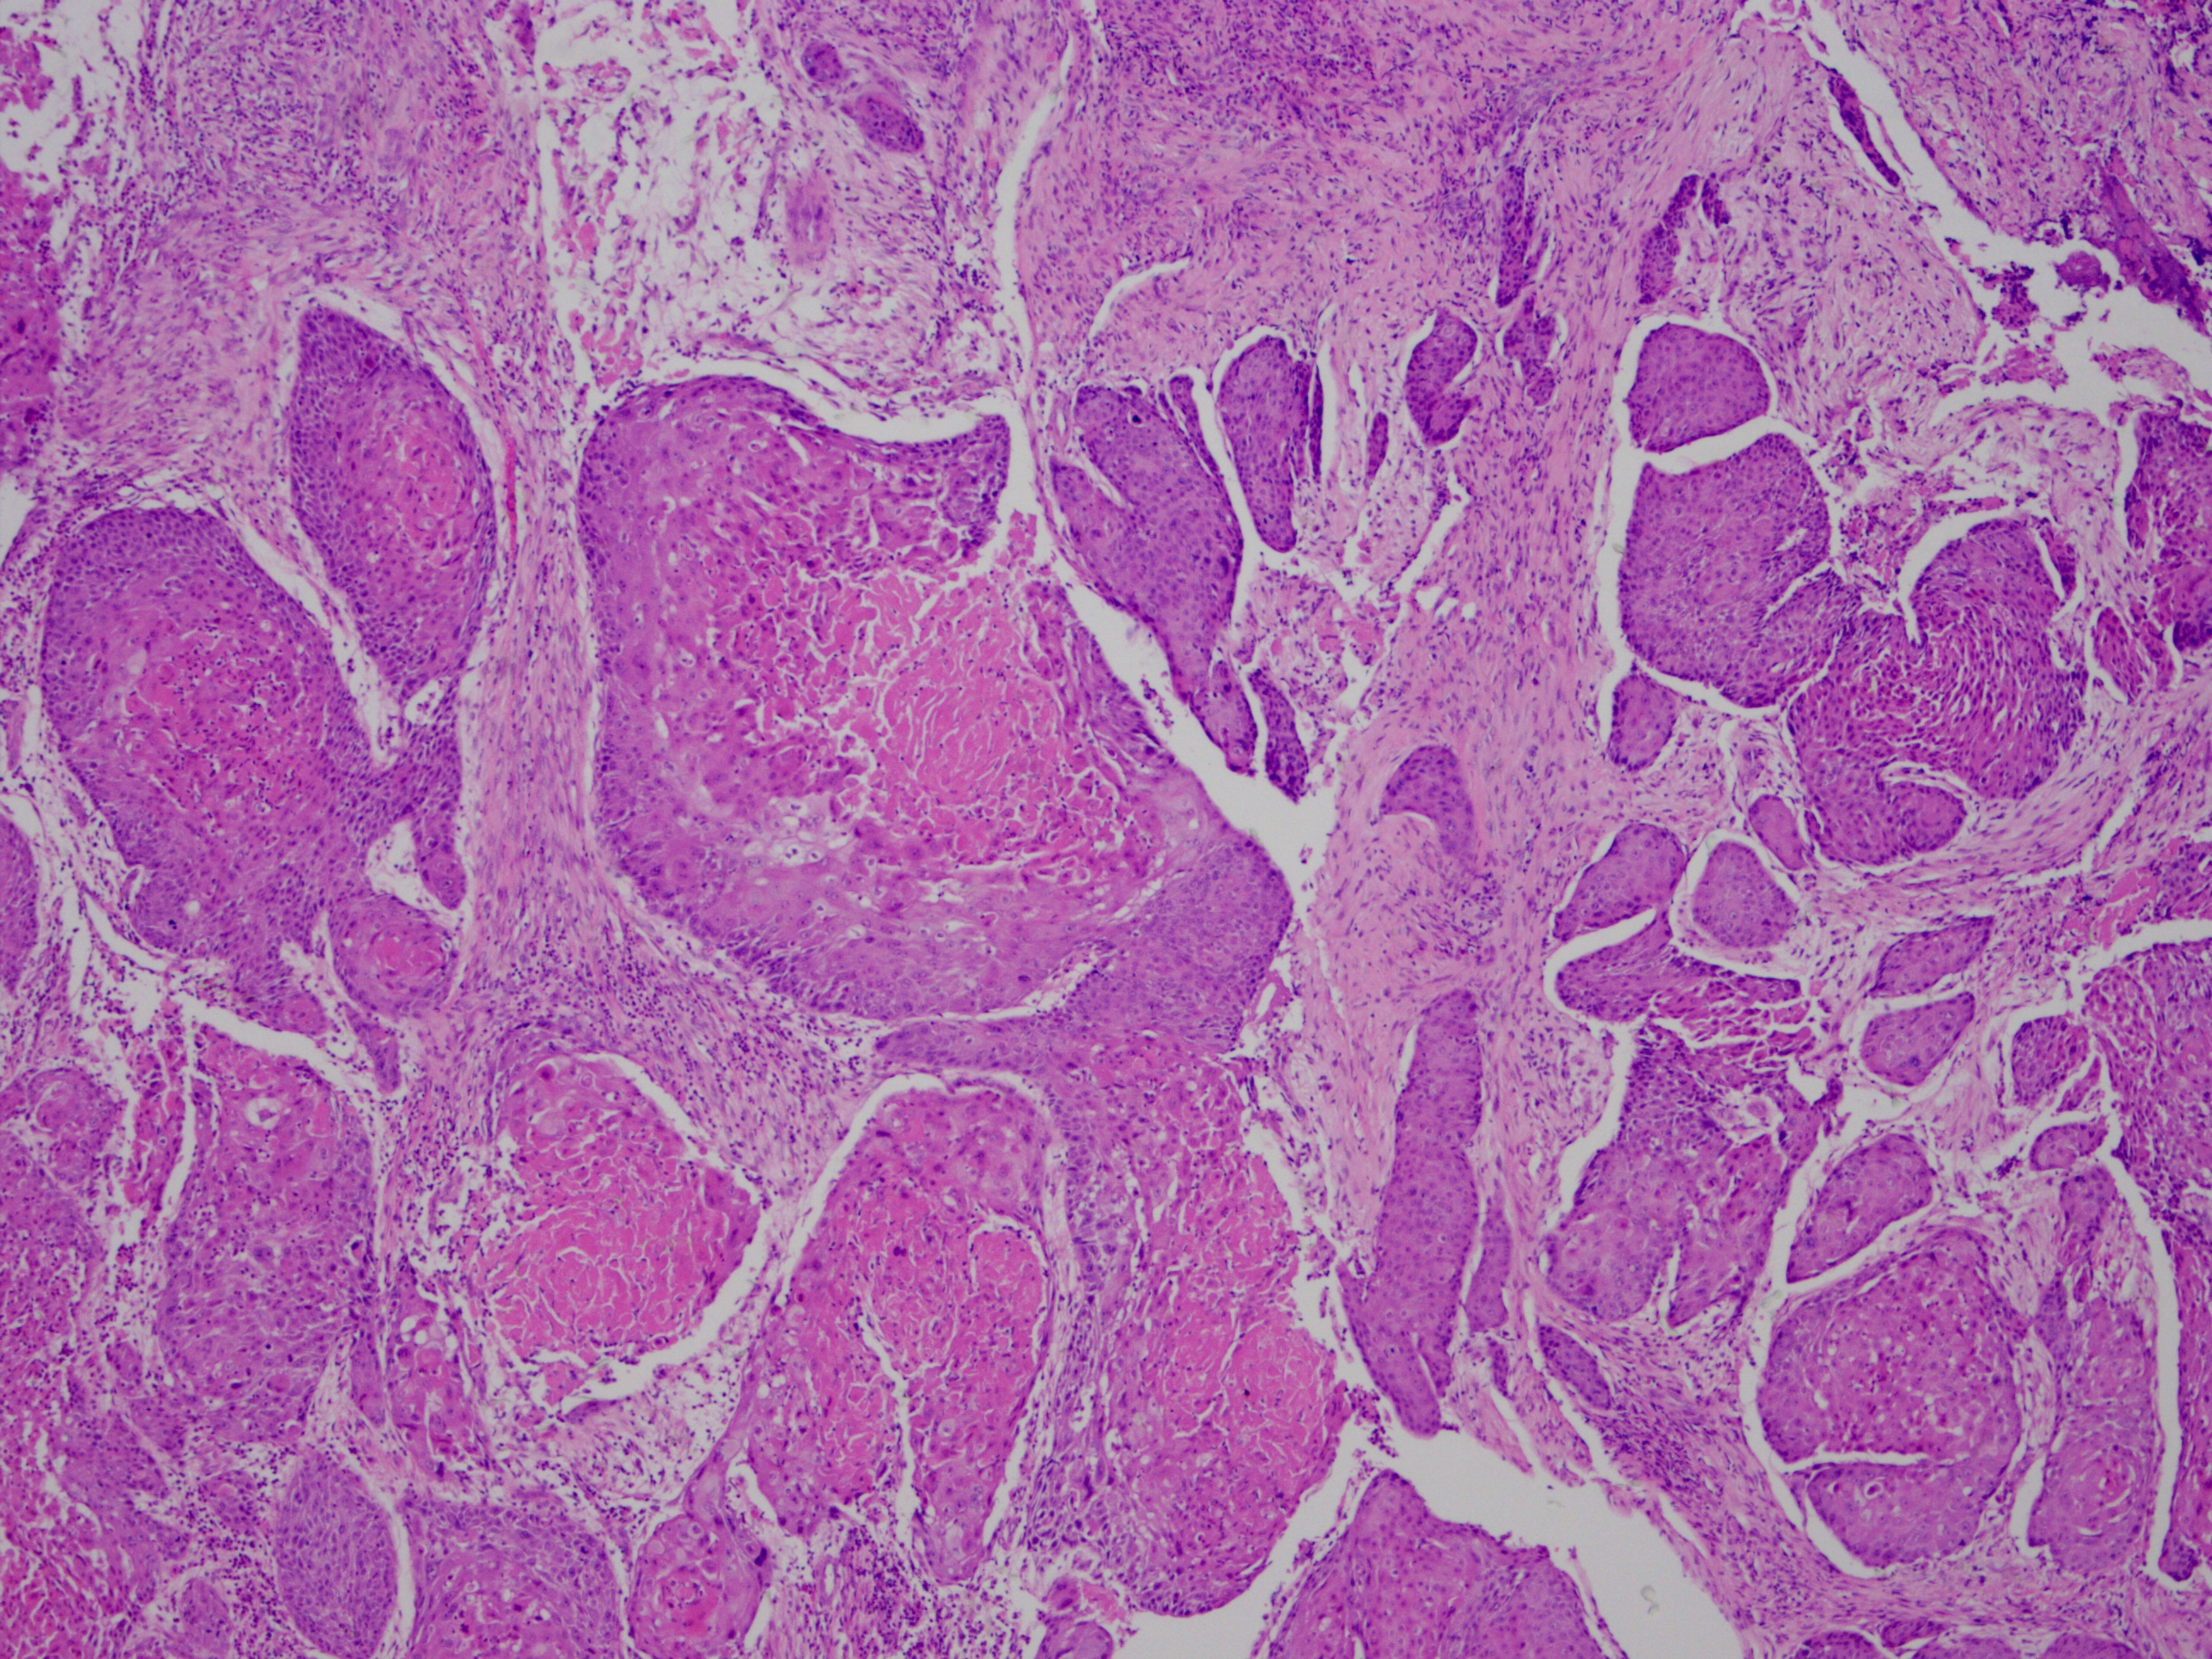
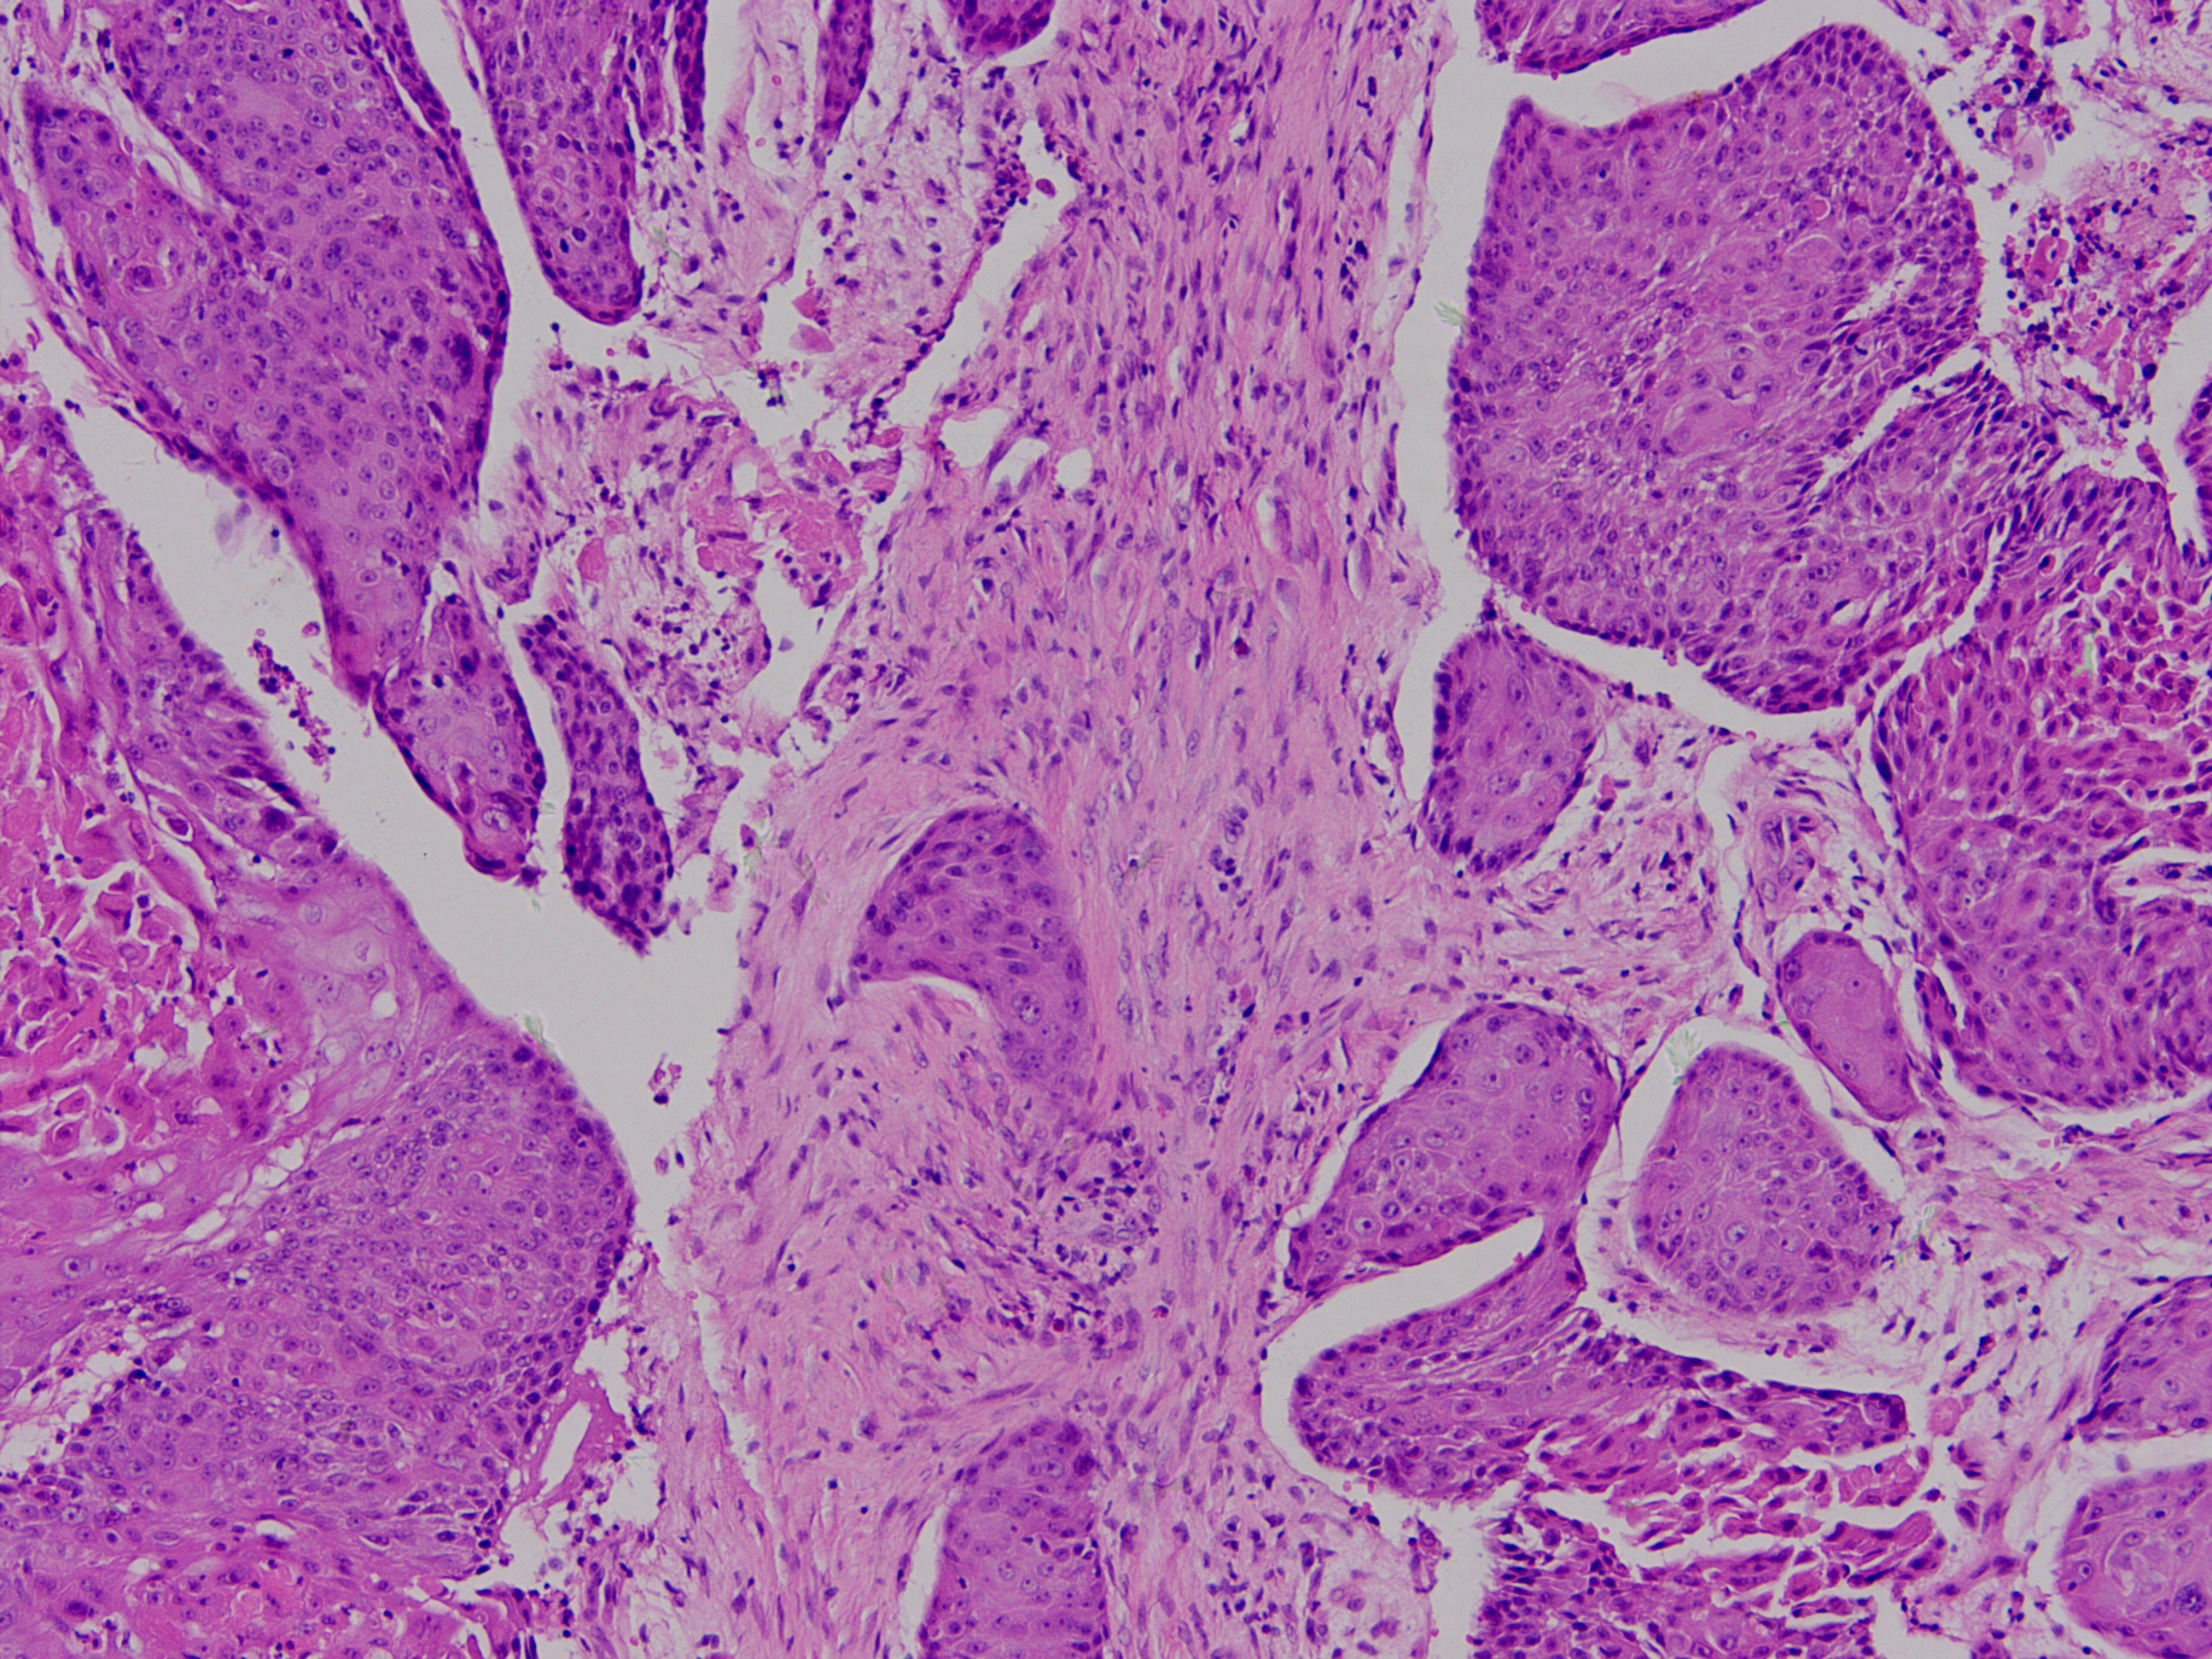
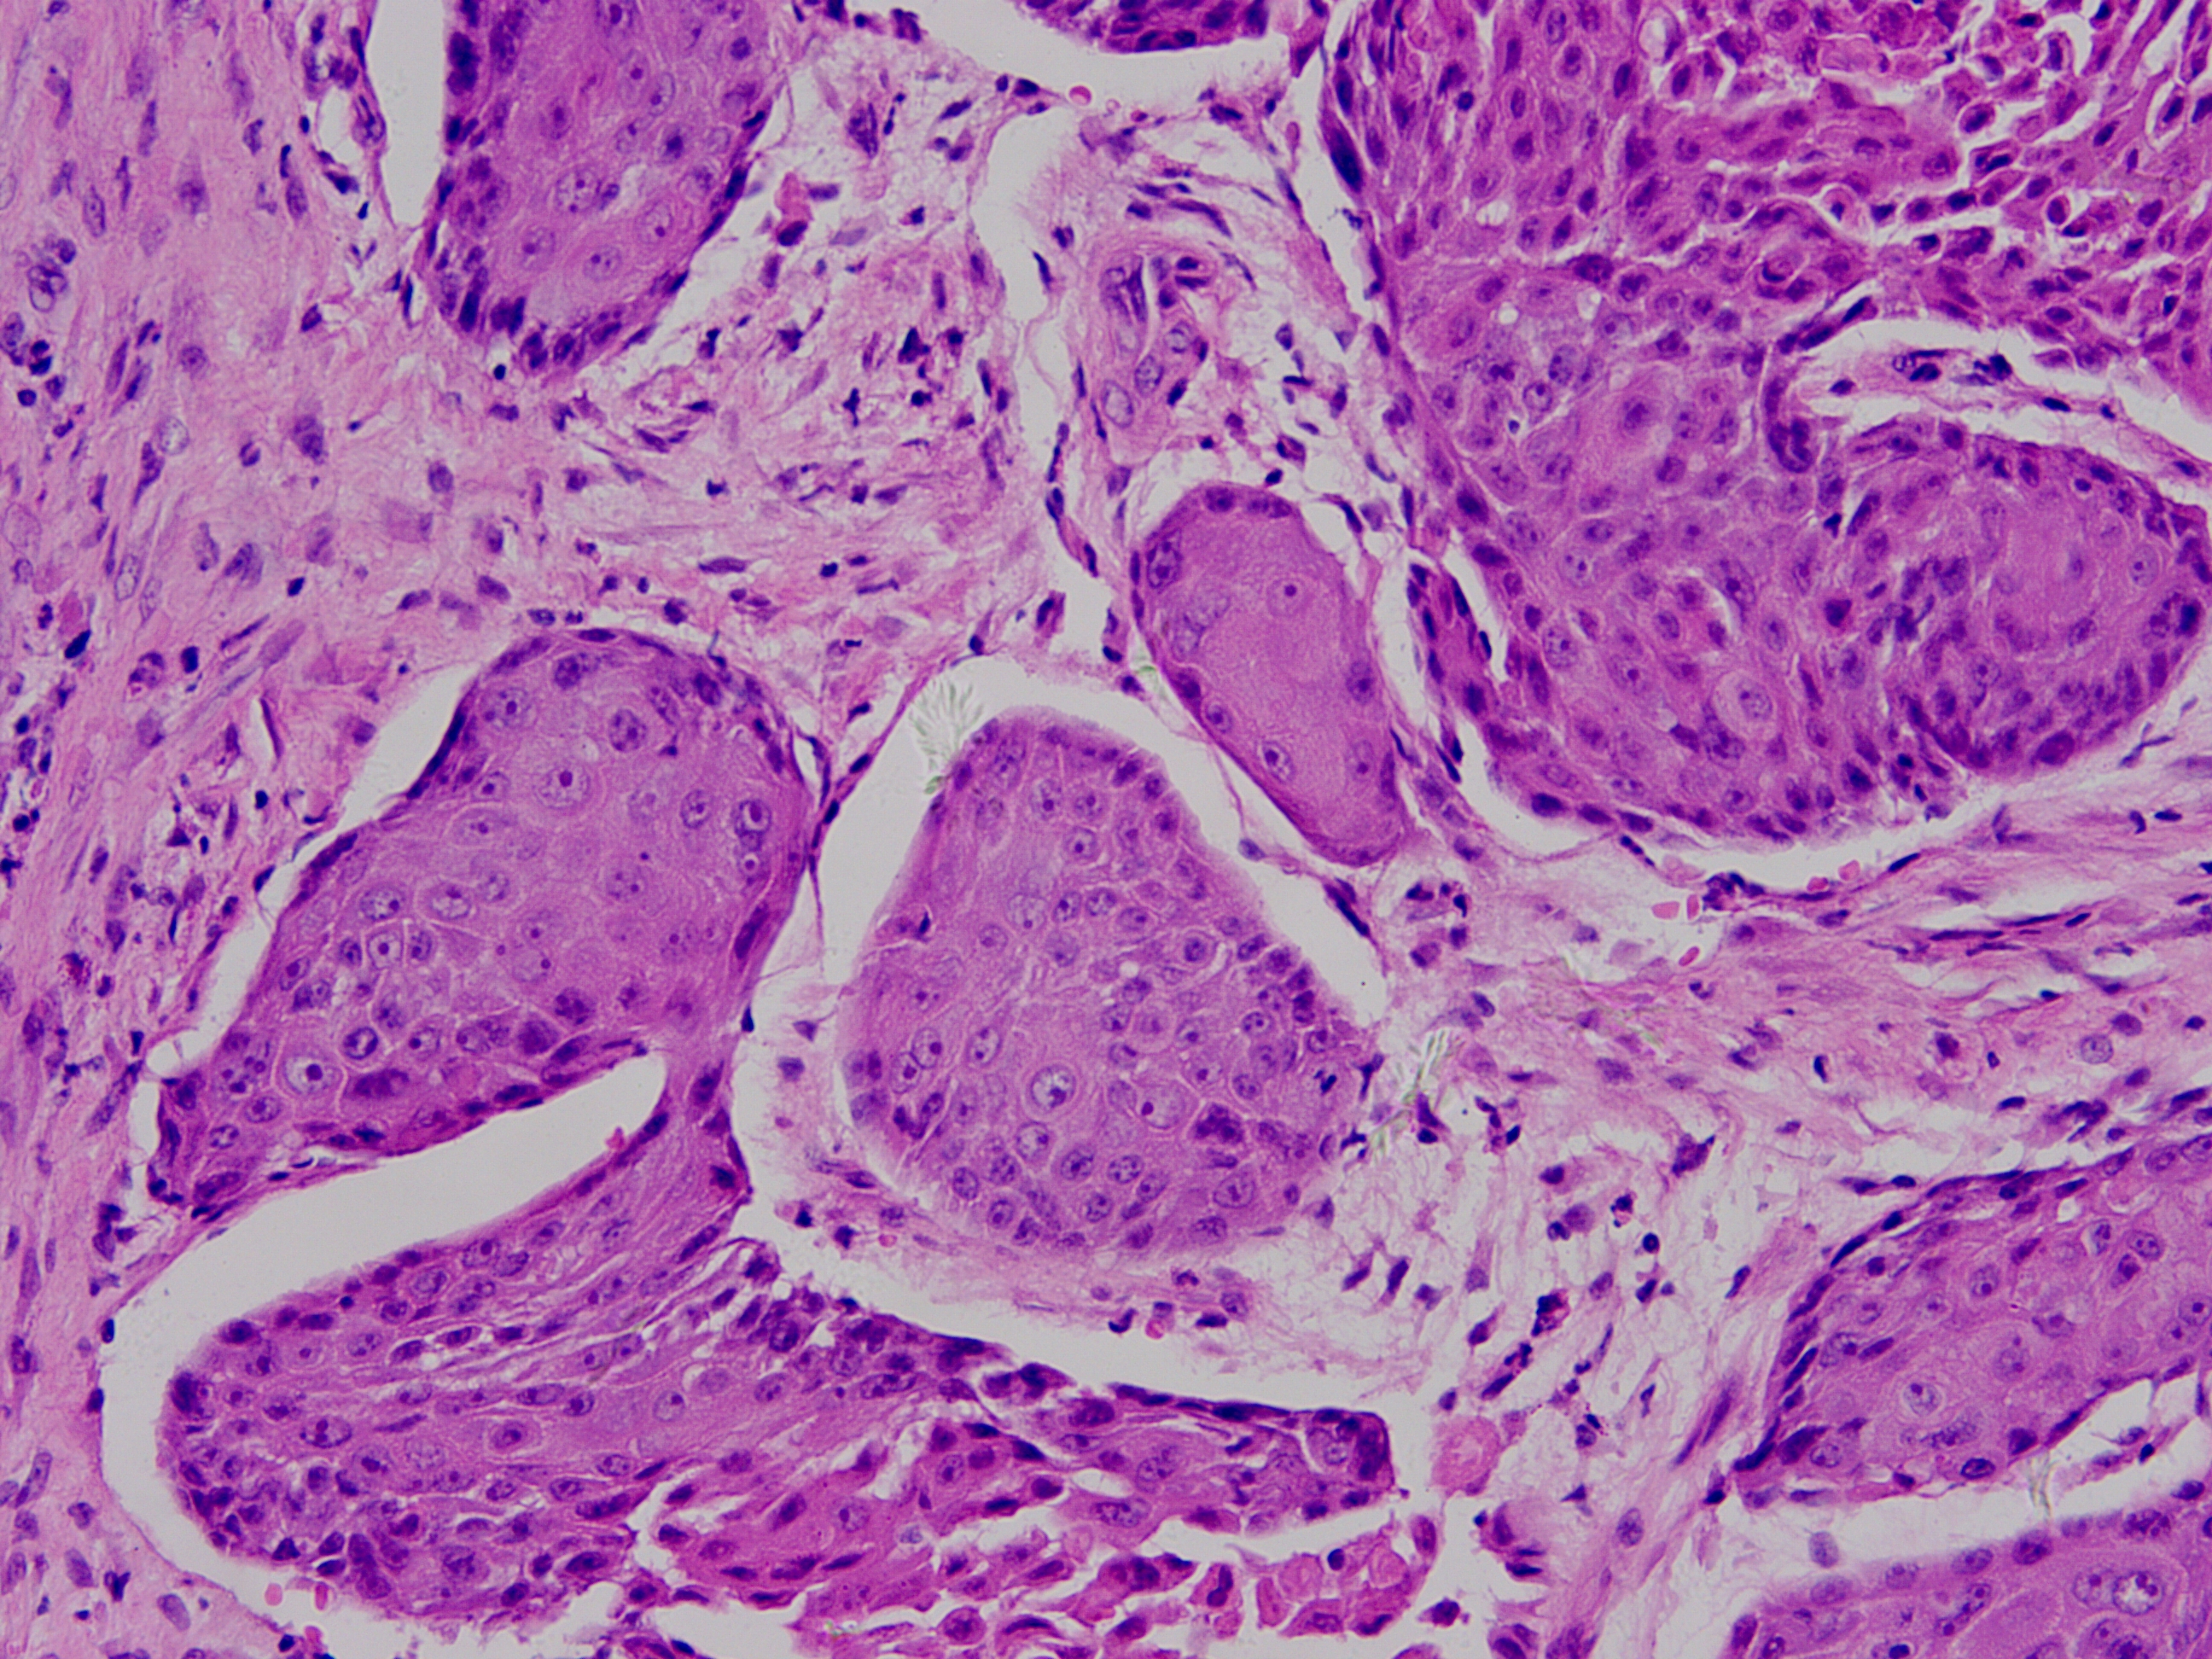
Hematoxylin and eosin section from the gingiva or jaw, with the core of the tumor photographed through the microscope at original magnifications of x40, x100 and x200, in that order.
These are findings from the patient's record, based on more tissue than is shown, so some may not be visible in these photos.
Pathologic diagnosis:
Oral squamous cell carcinoma, moderately differentiated.
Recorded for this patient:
The patient's record lists lymph node metastasis. The record shows no vascular invasion or perineural invasion. The resection margin was clear of tumor.